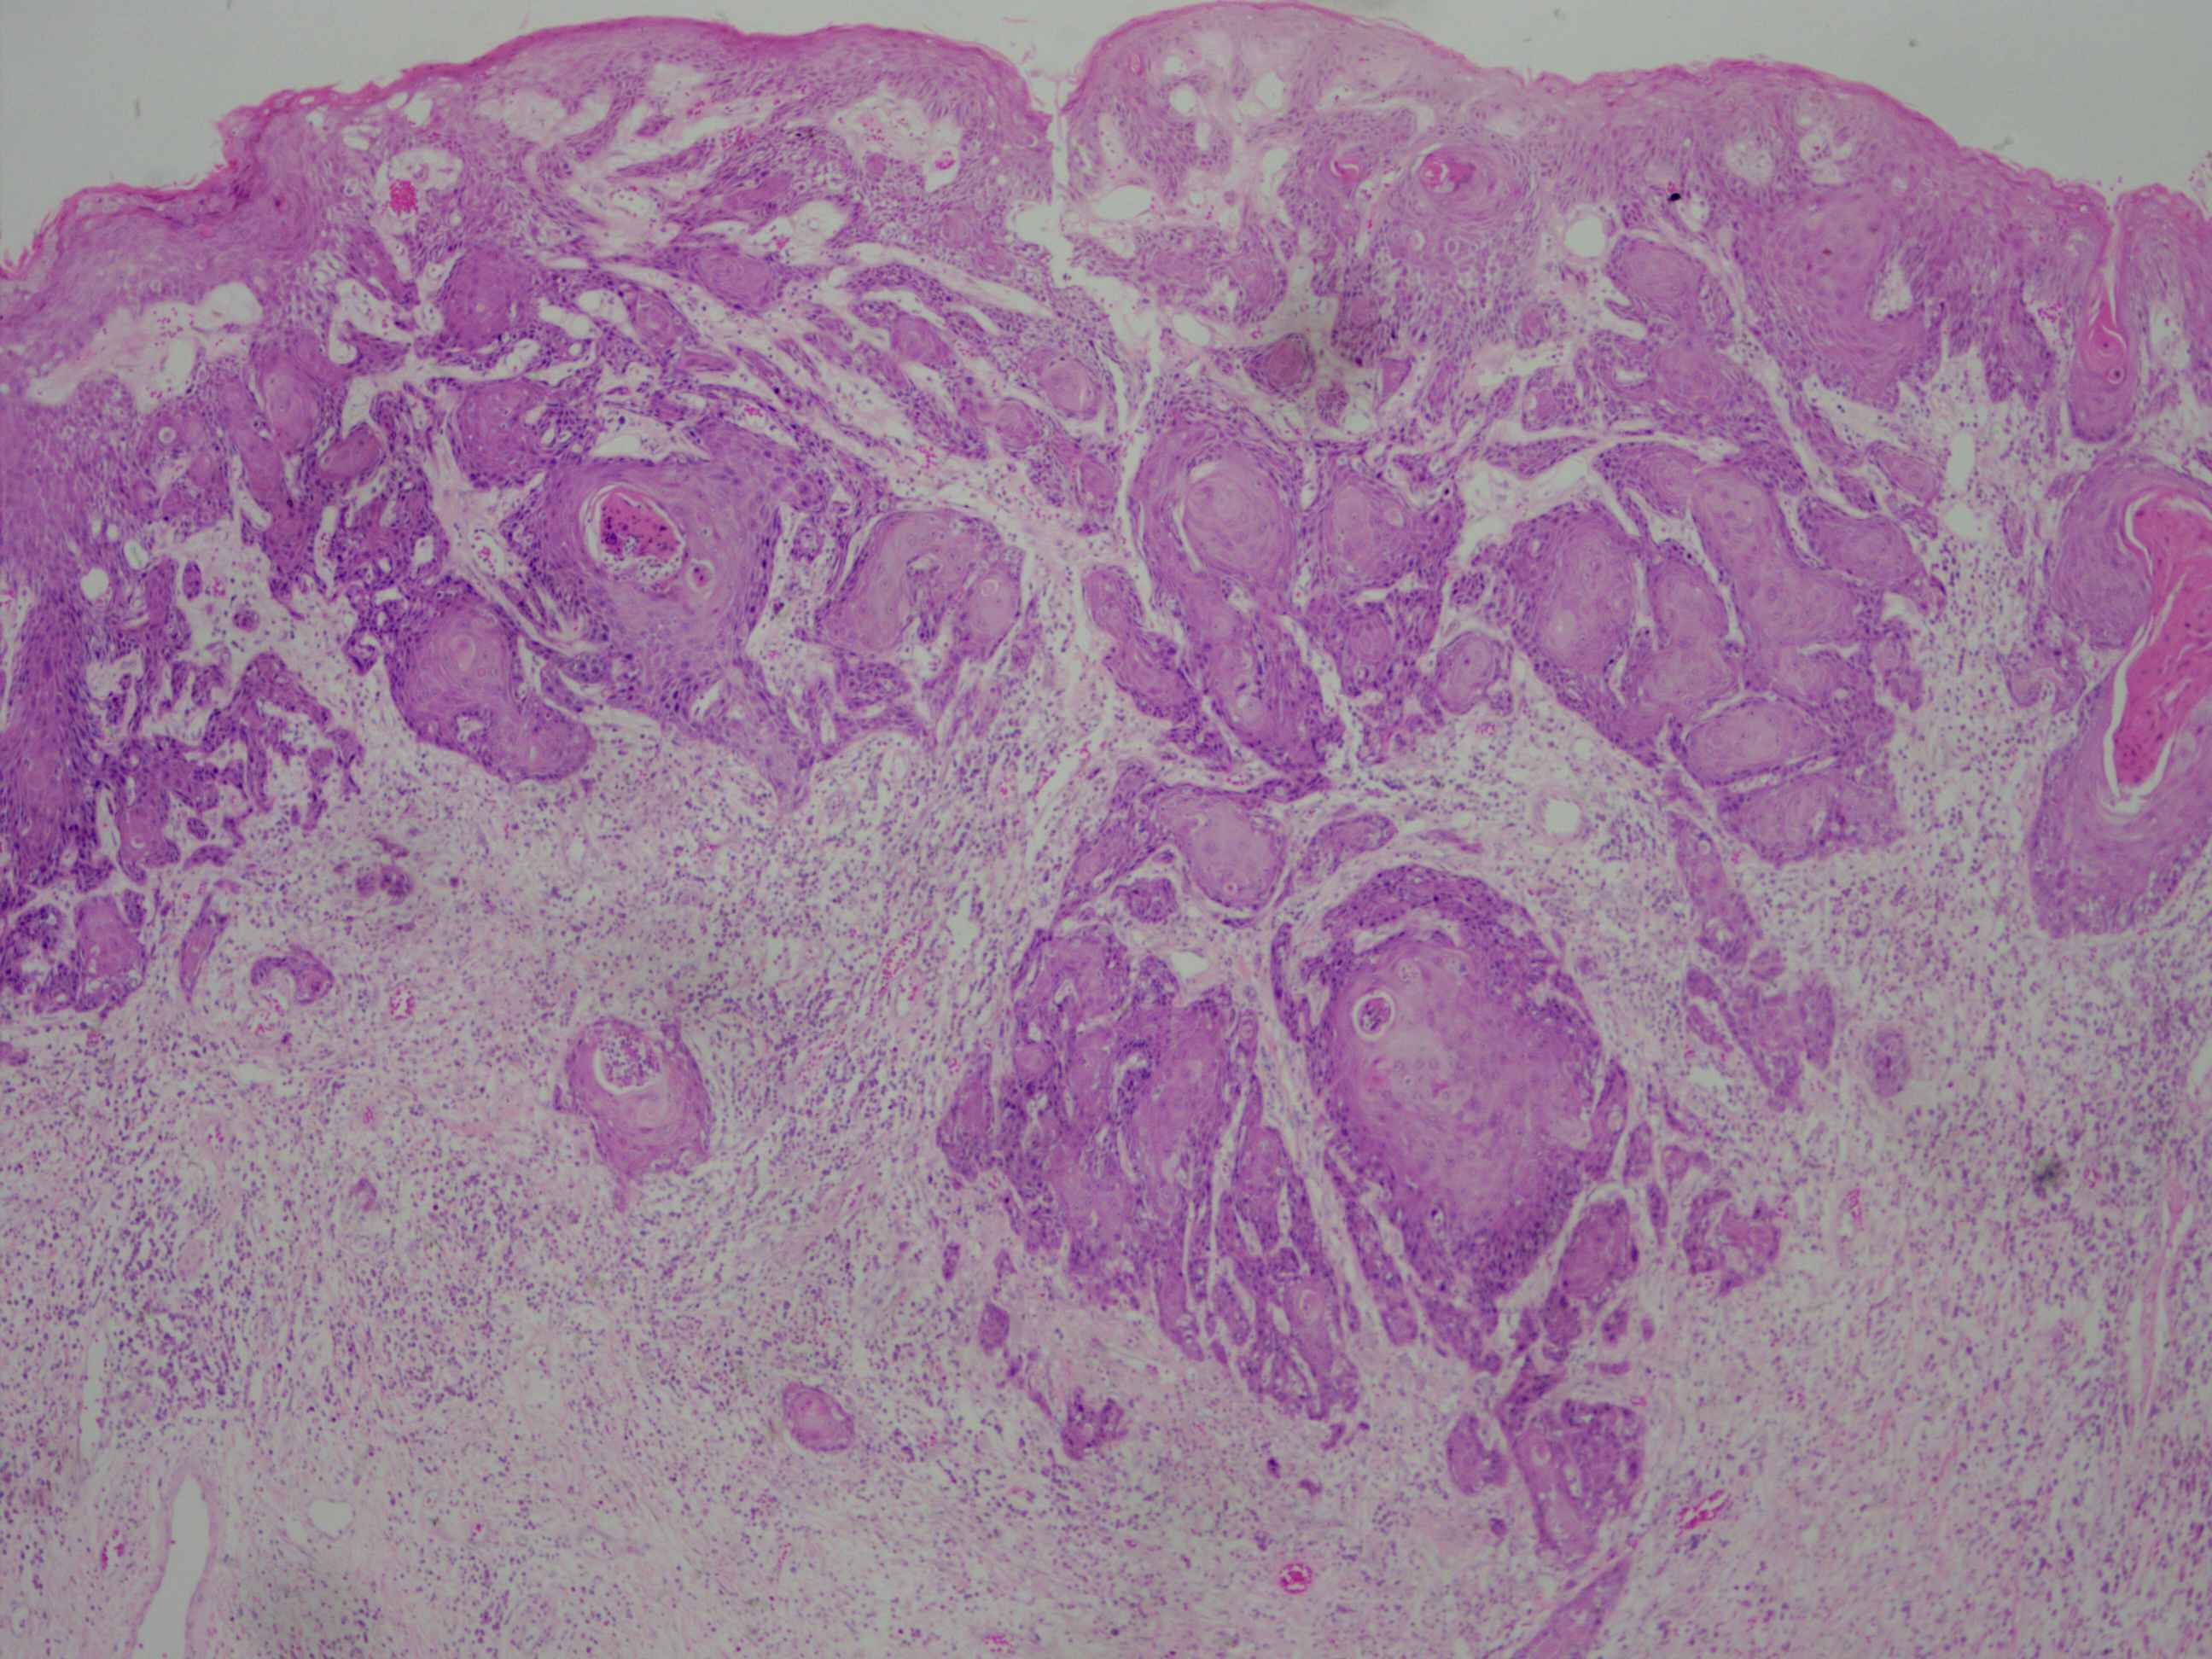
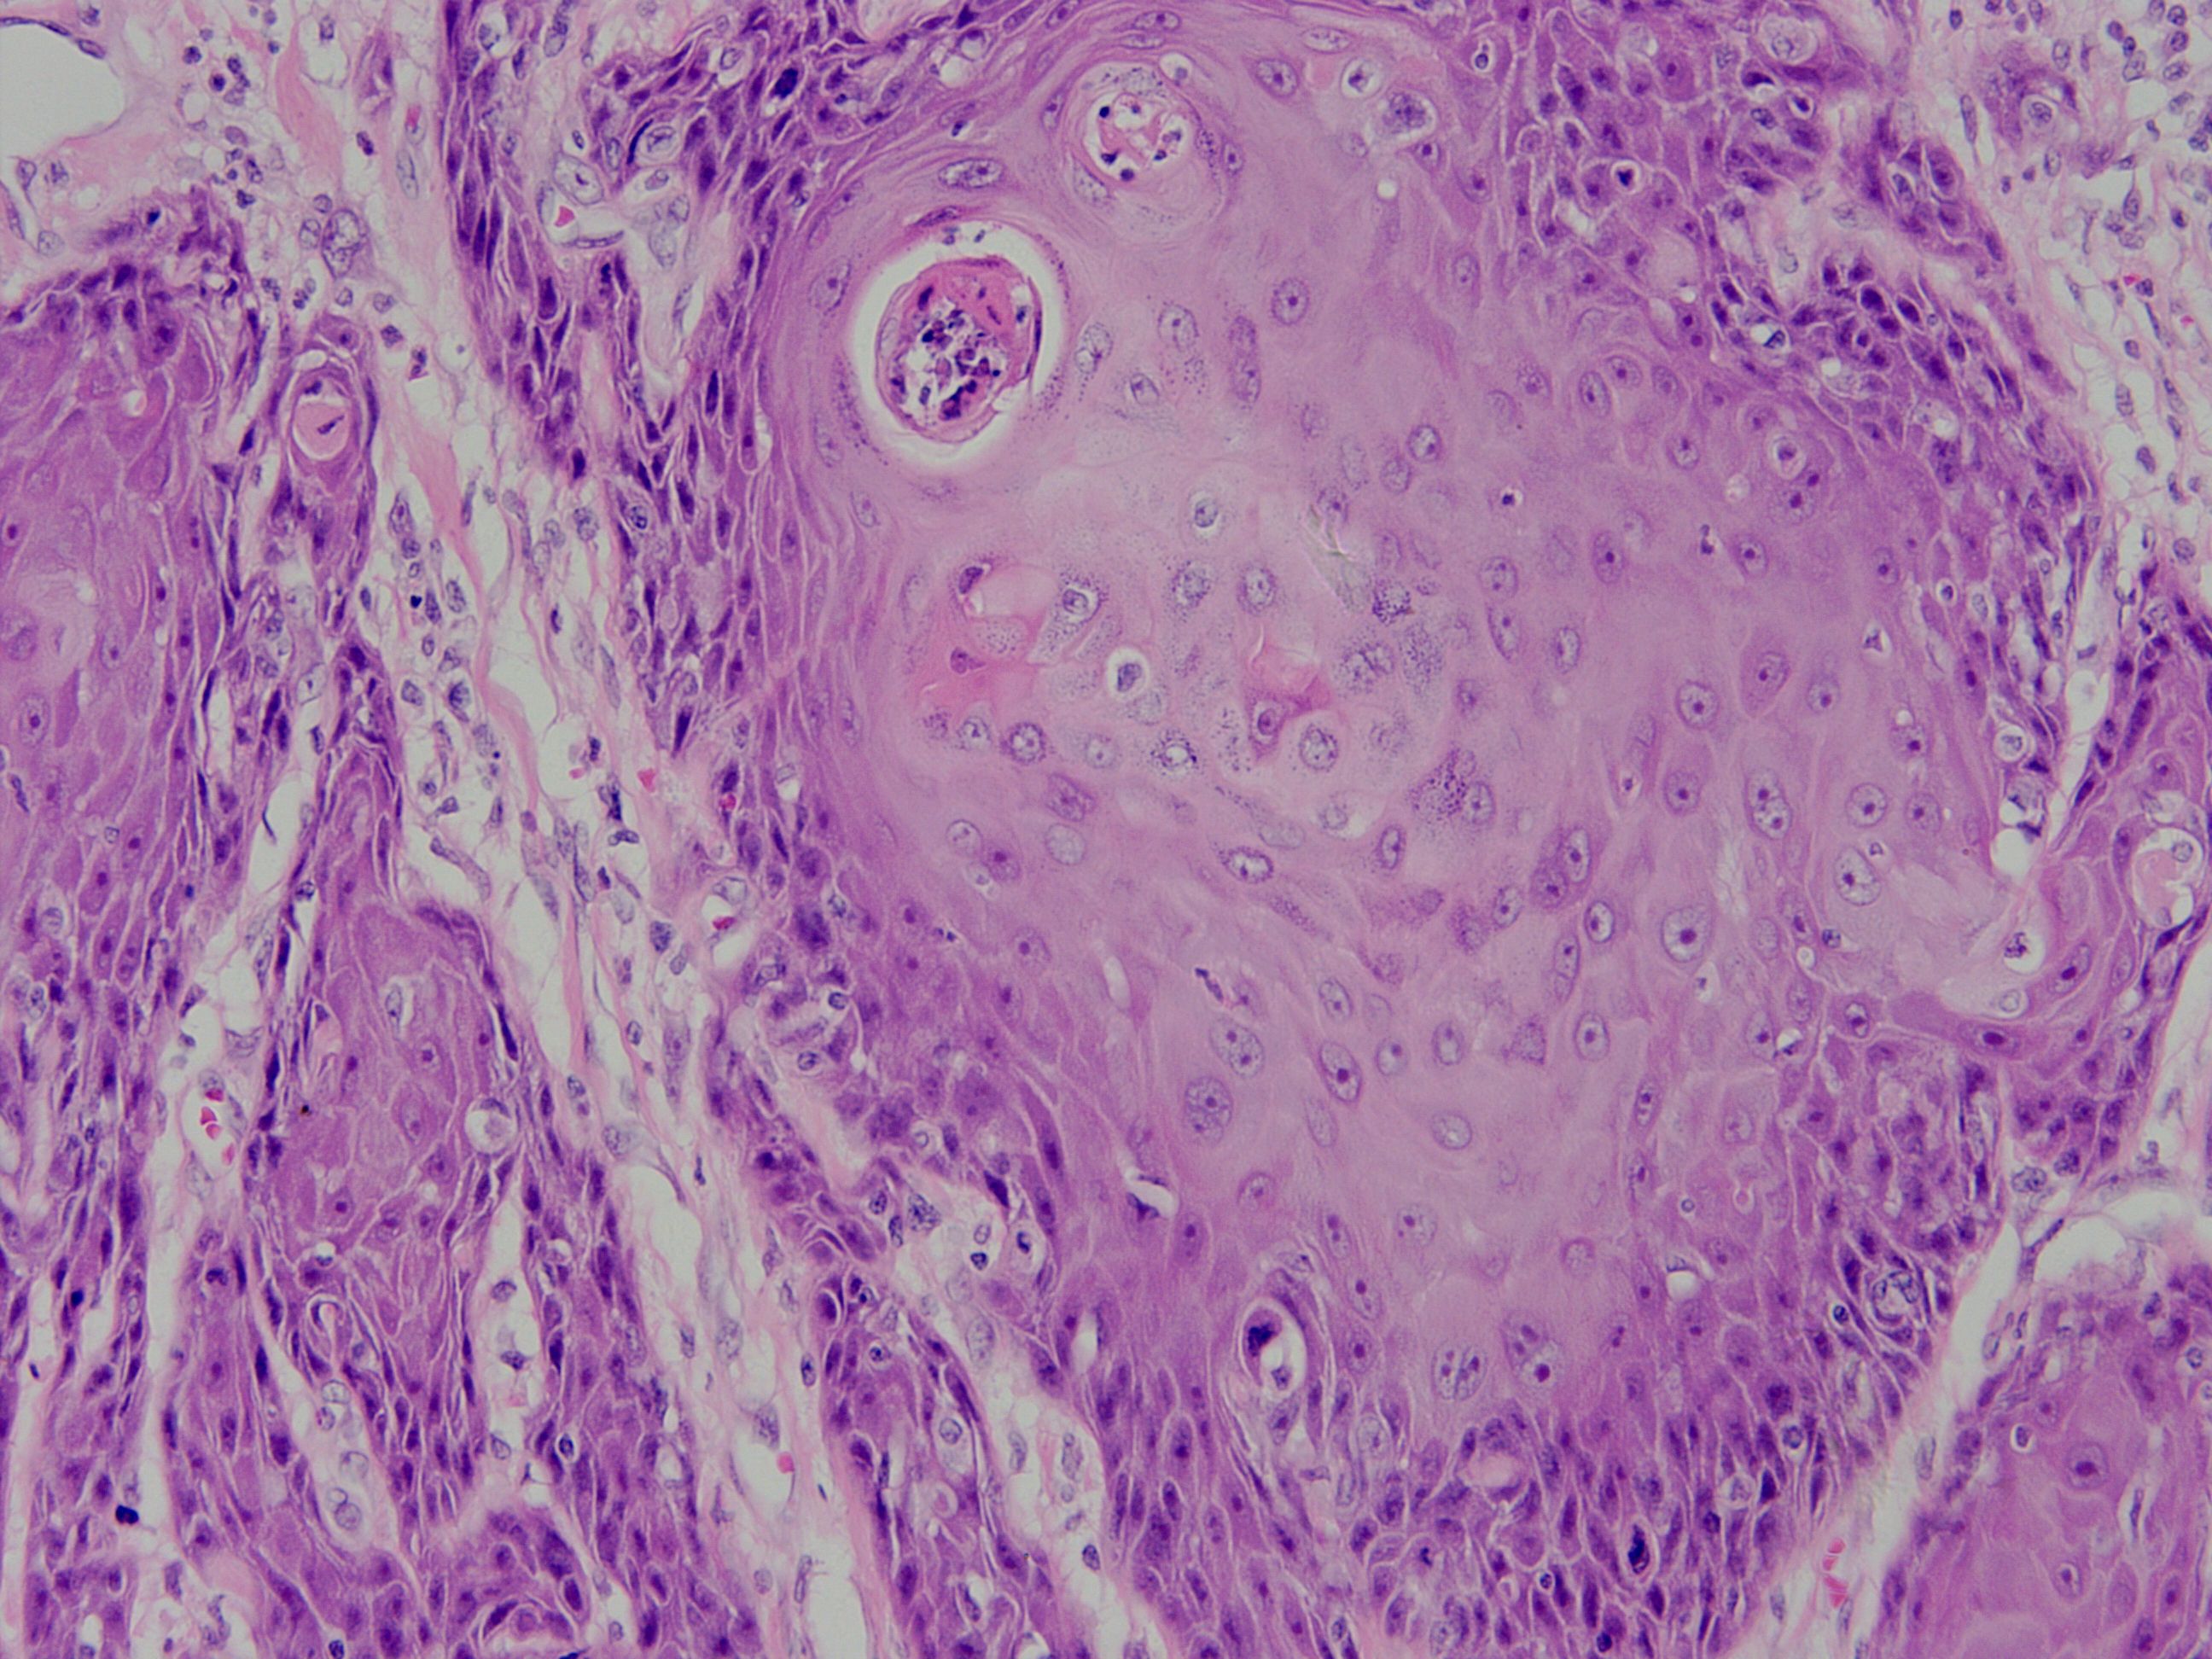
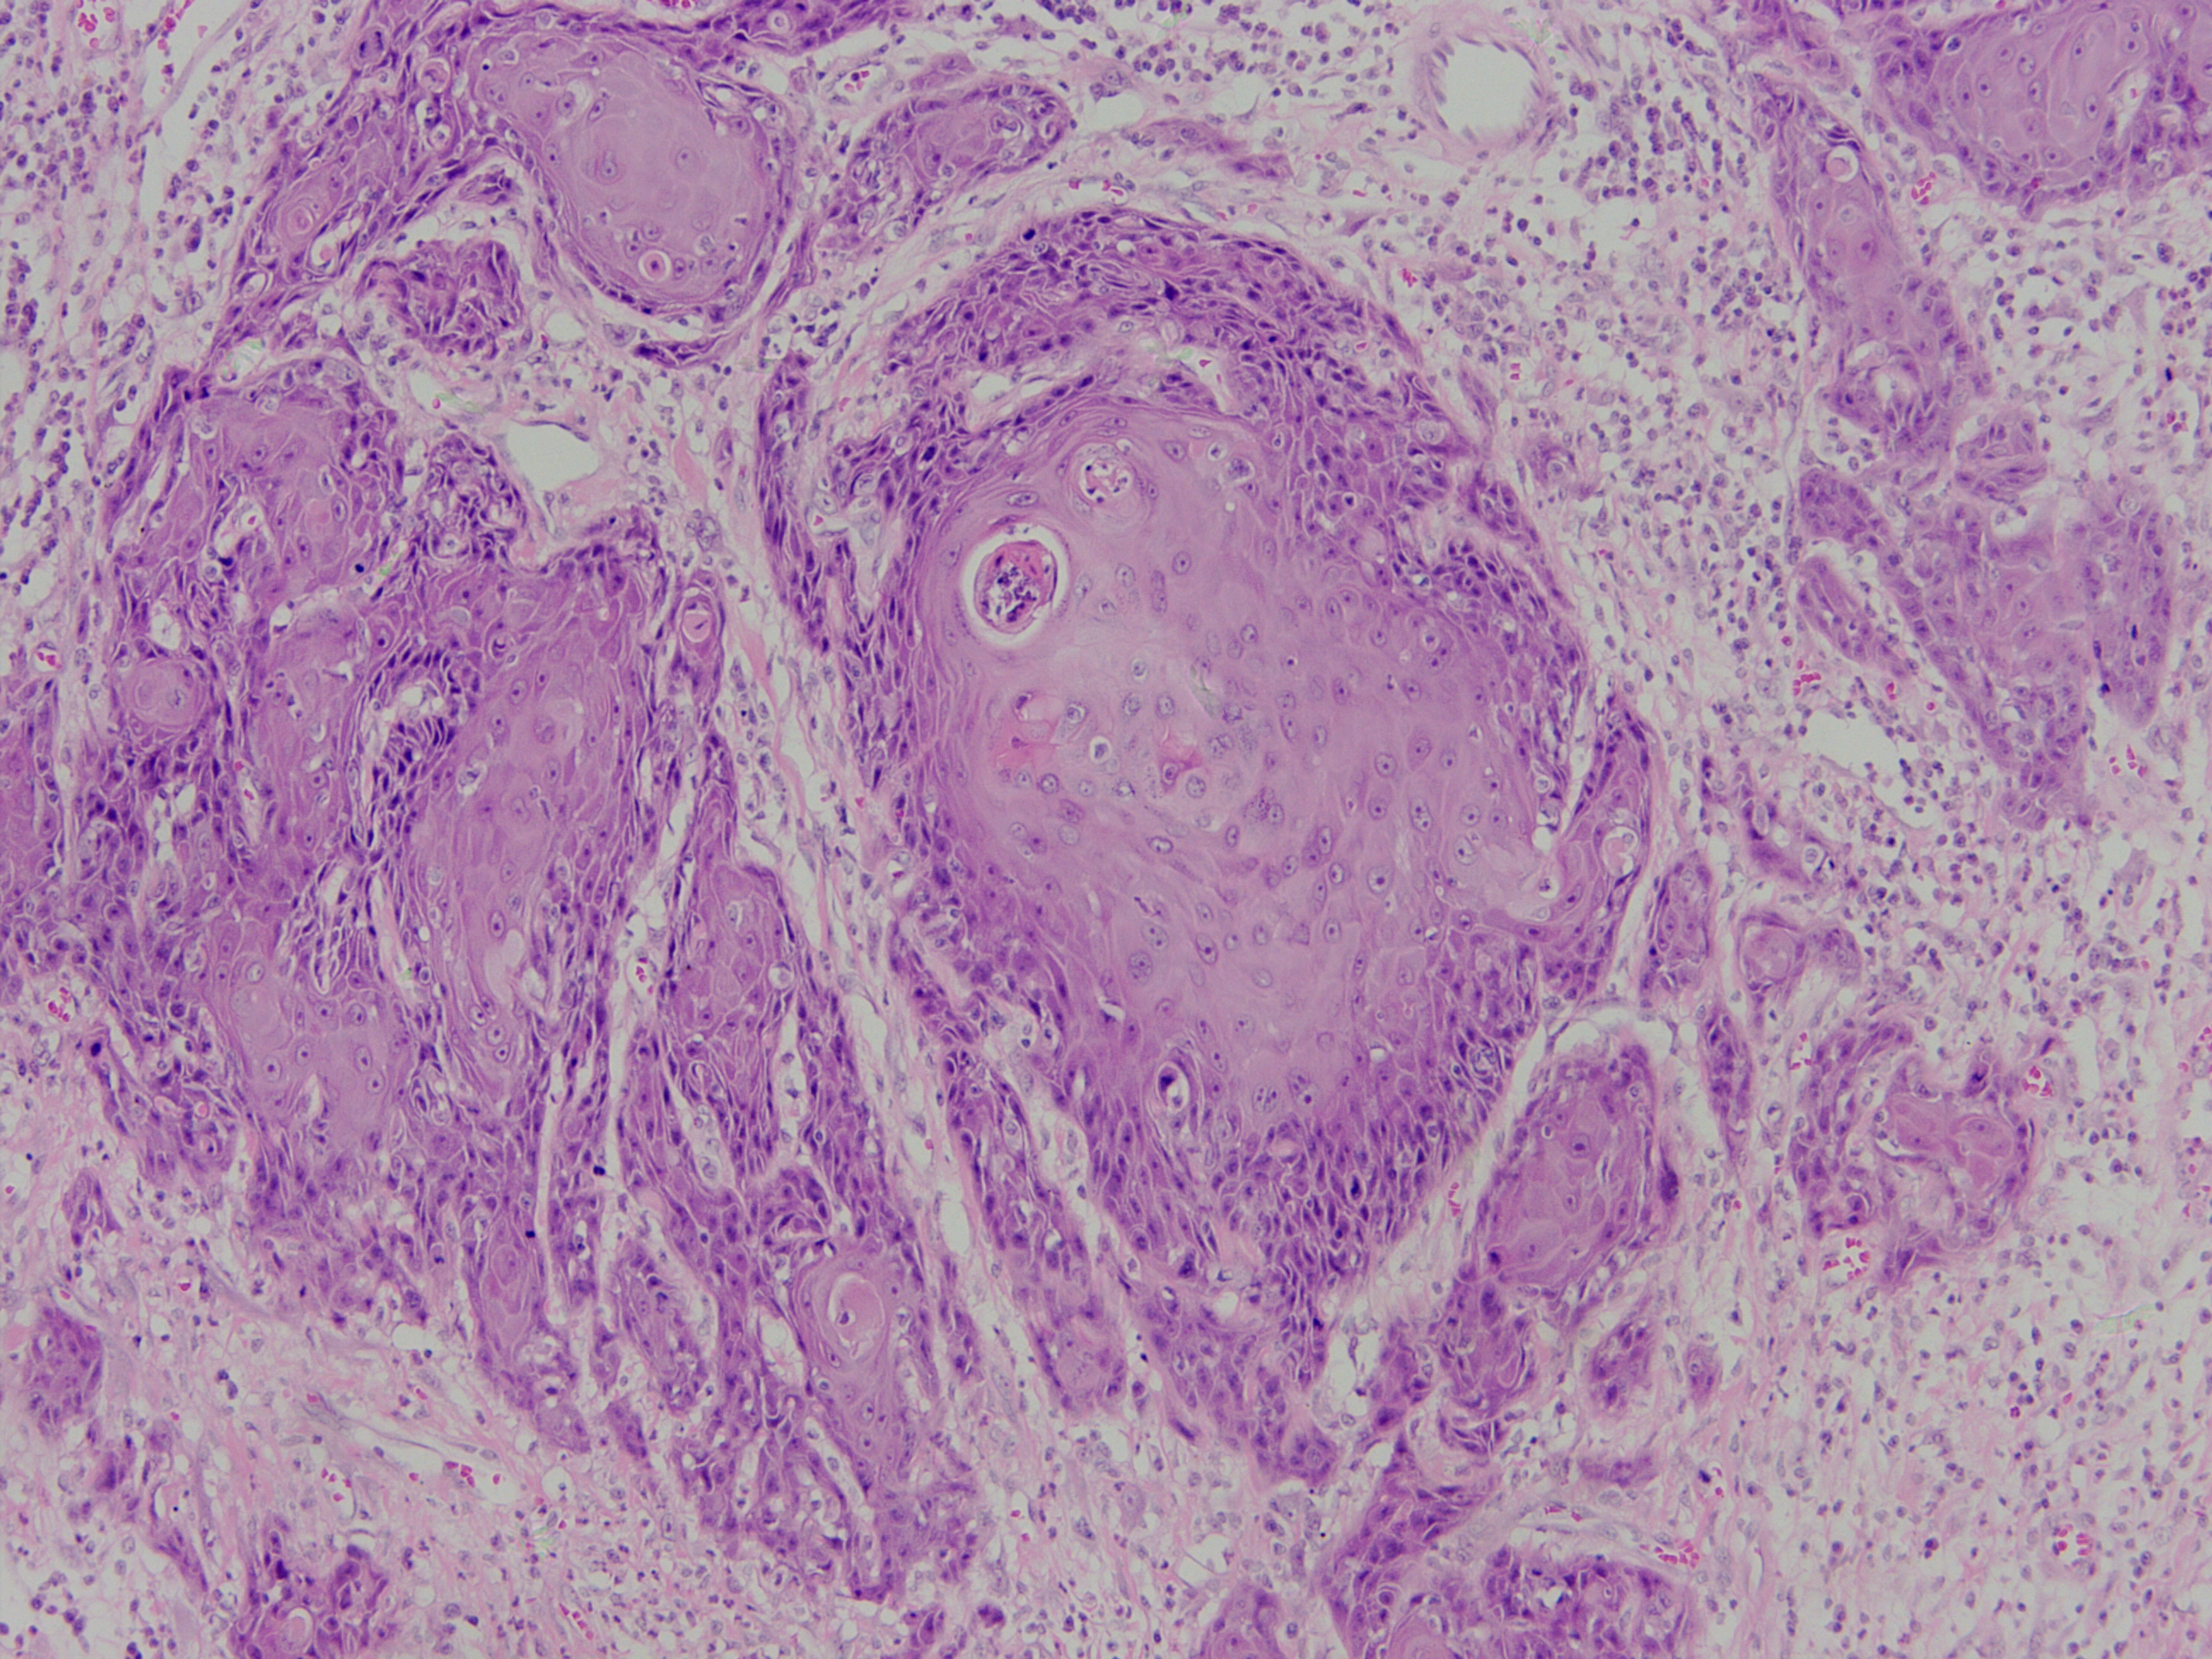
Histology of a lesion of the inner cheek (H&E). The pathologist photographed the lesion using 4x, 20x and 10x objectives, in that order.
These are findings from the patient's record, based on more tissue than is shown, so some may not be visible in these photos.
Diagnosis: oral squamous cell carcinoma
Tumor differentiation: well differentiated
Perineural invasion (PNI): none recorded
Vascular invasion: none recorded
Resection margin: negative